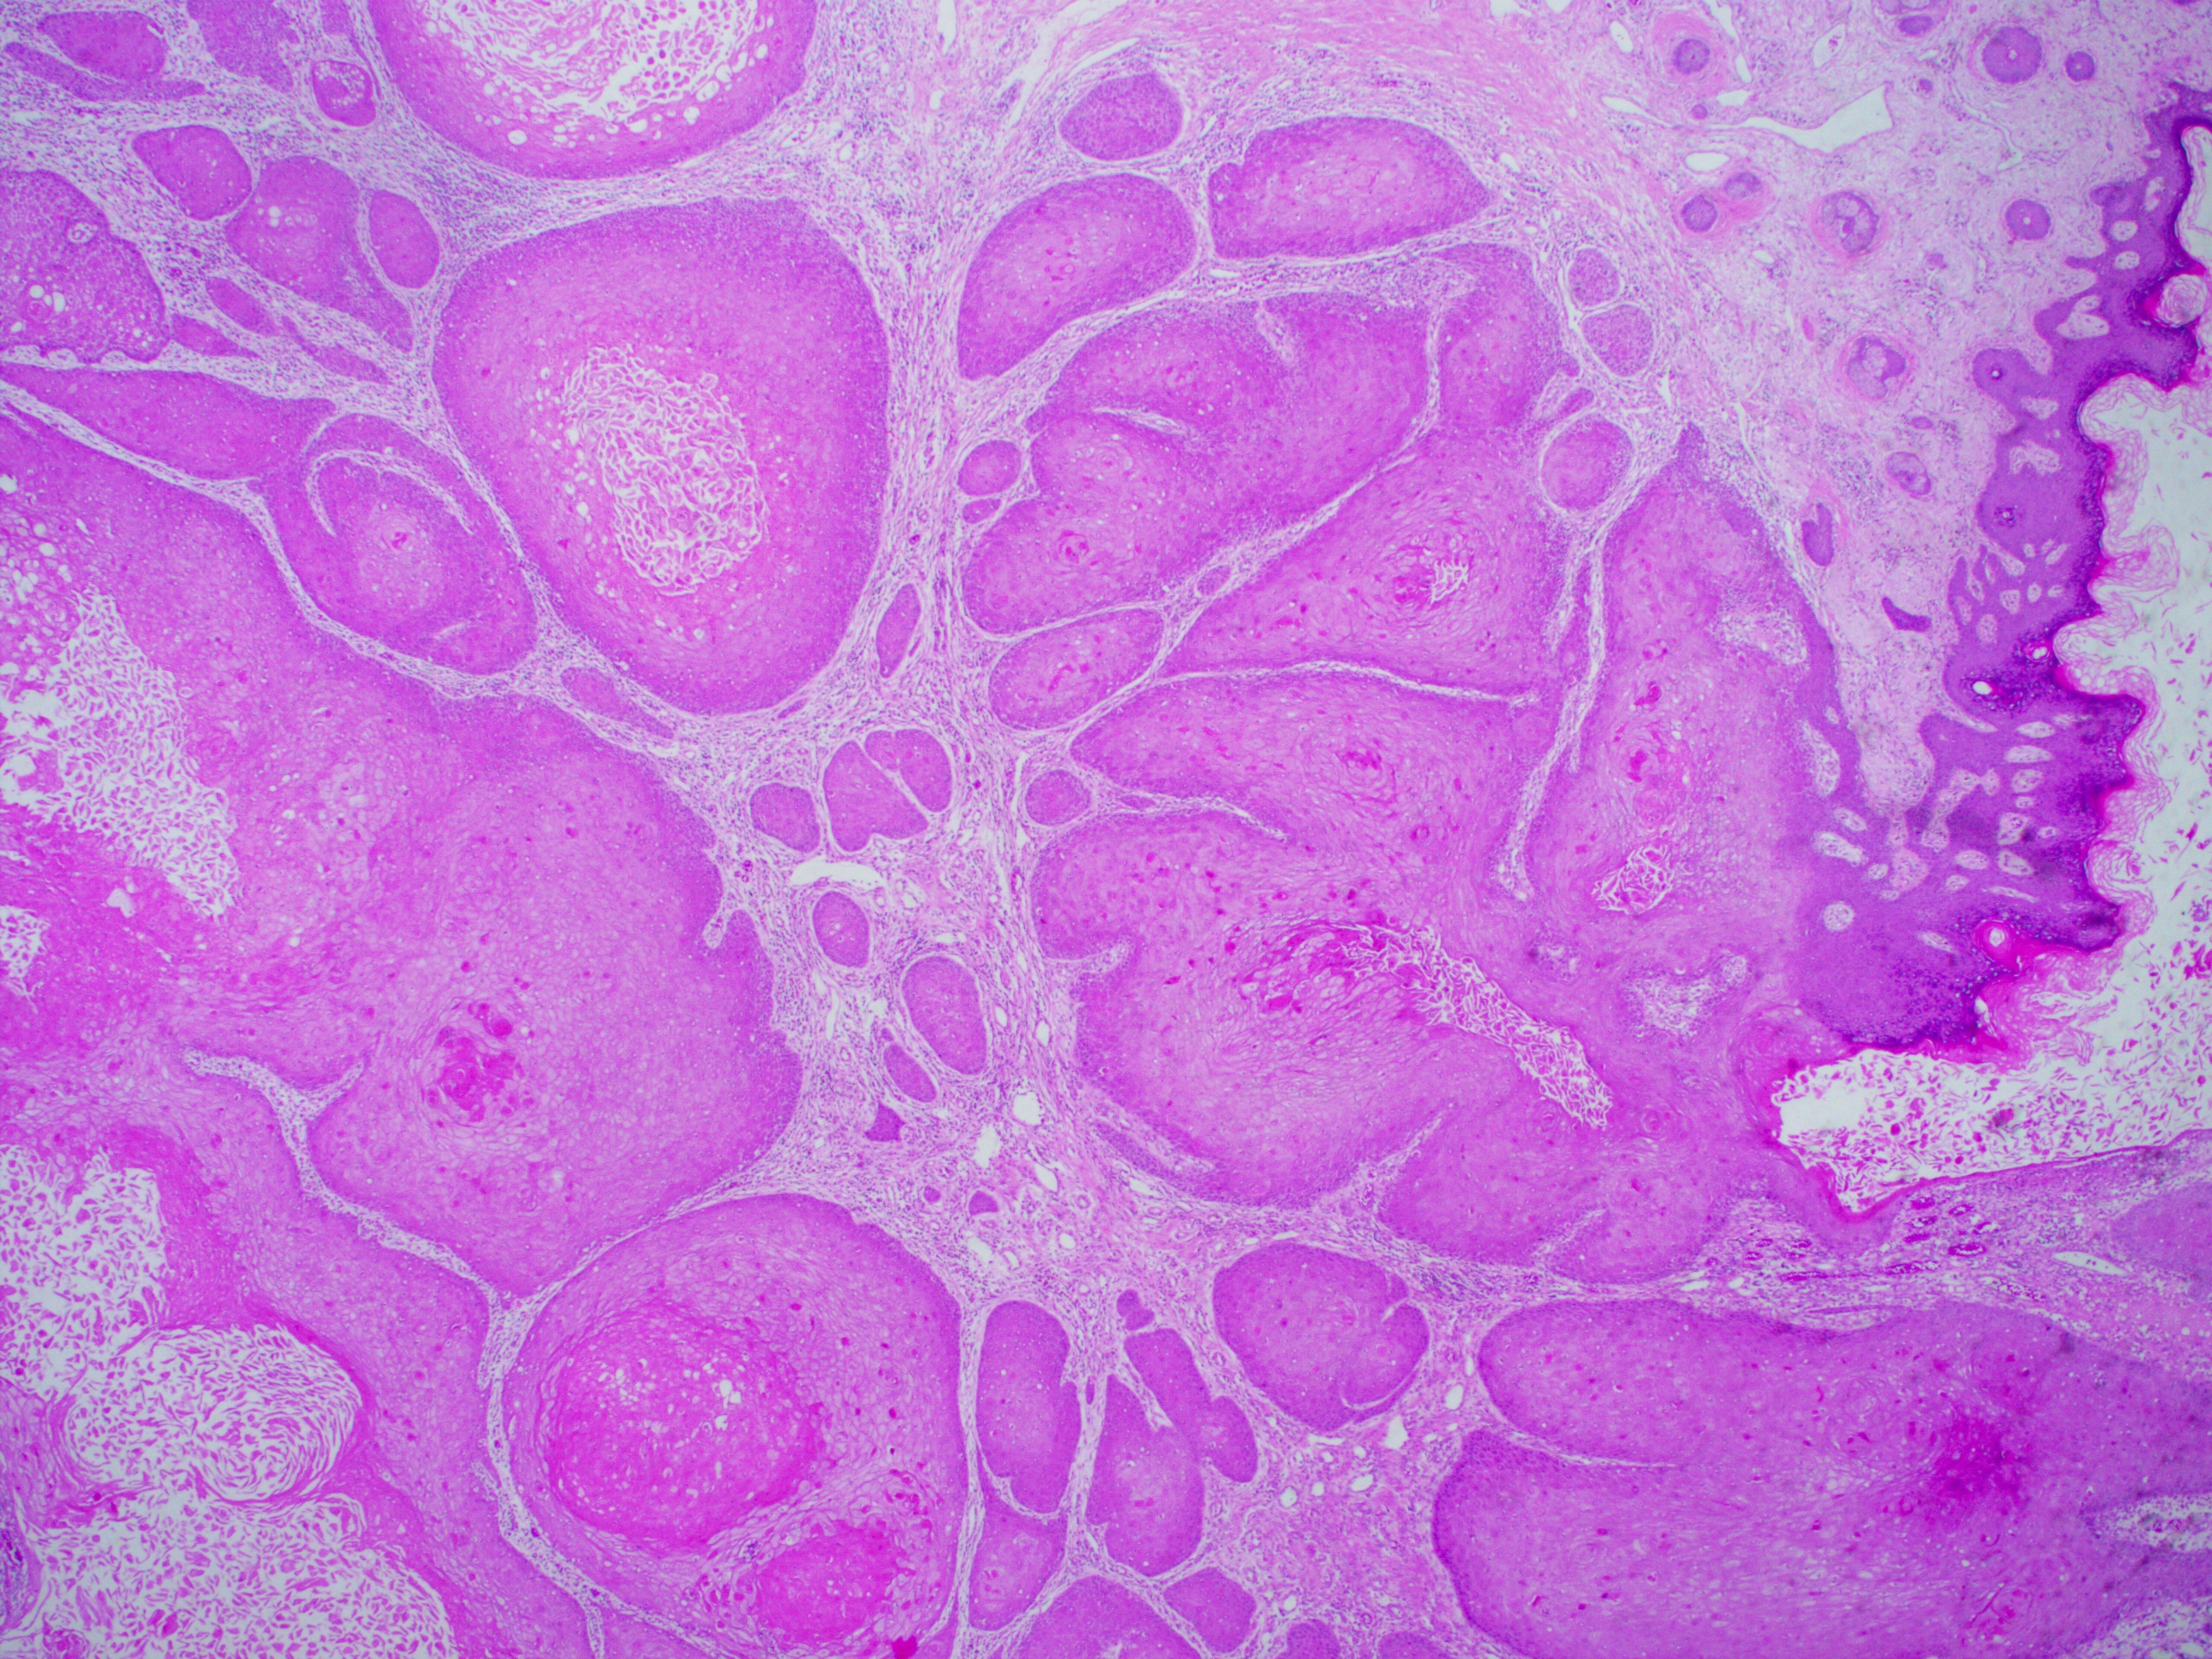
(H&E, ×20)
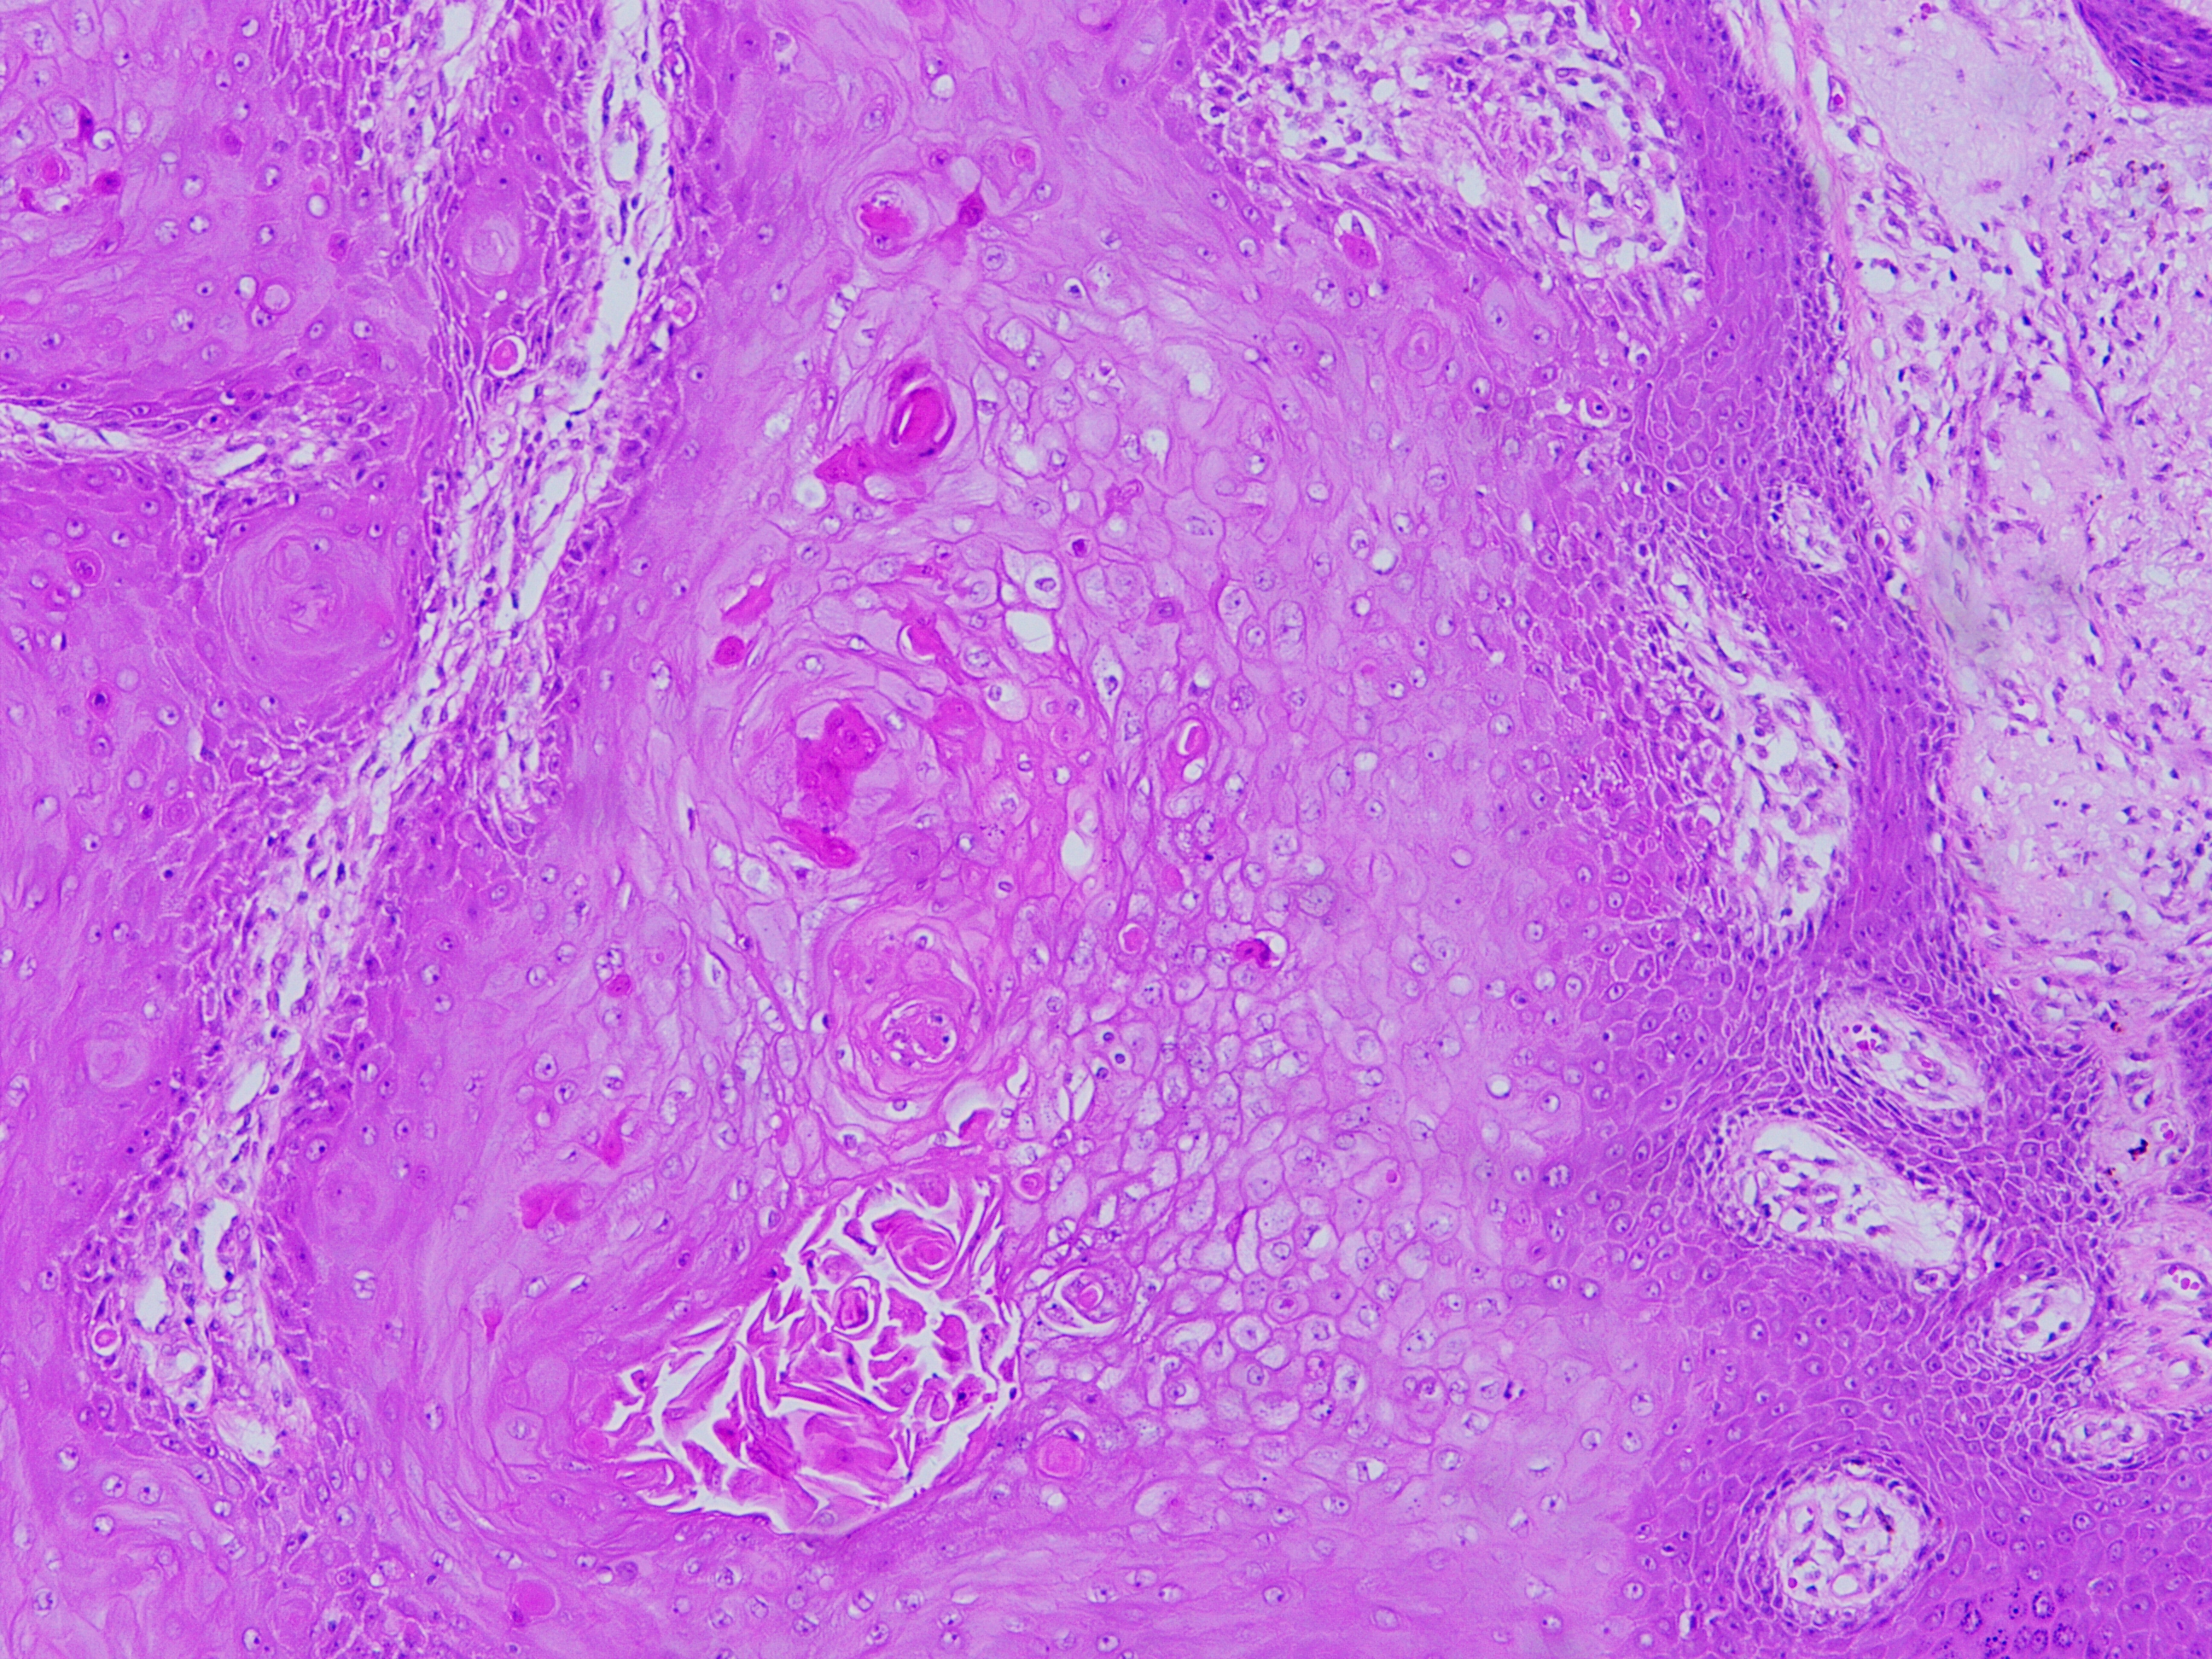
(H&E, ×100)
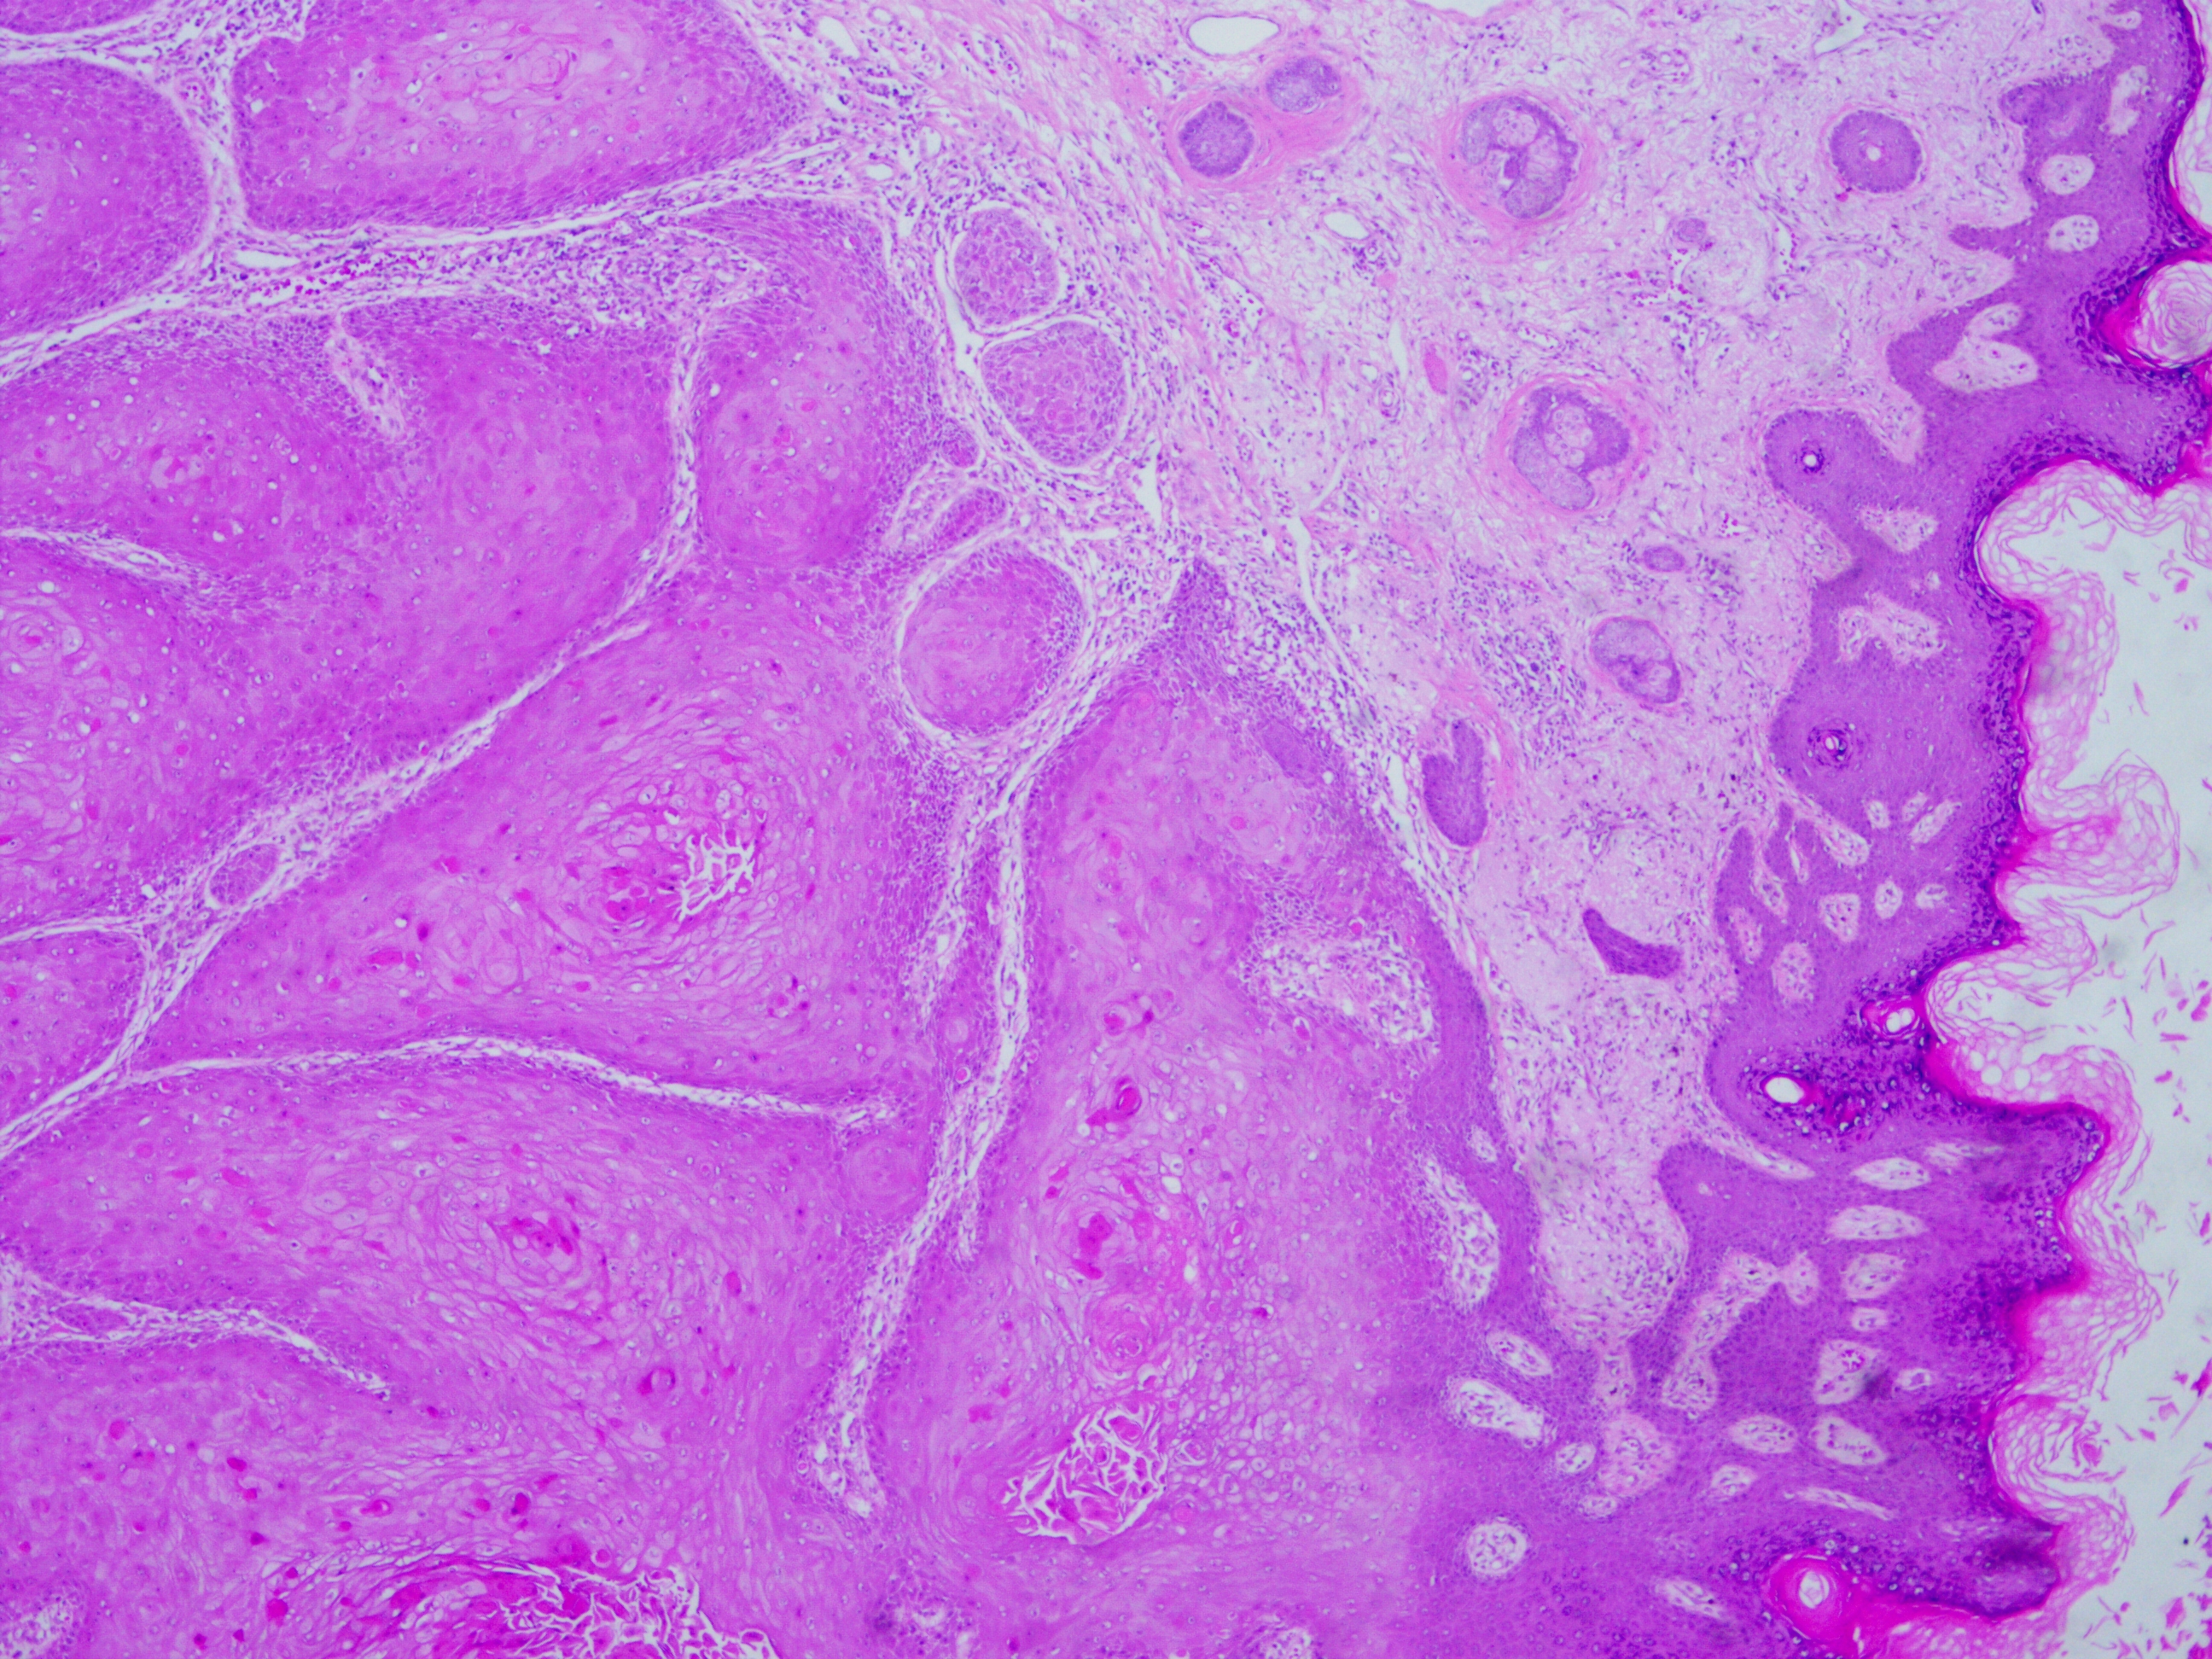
(H&E, ×40)
Histology of a lesion of the gingiva or jaw (H&E). The pathologist photographed the lesion.
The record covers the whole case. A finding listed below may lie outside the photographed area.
Pathology gave a diagnosis of well differentiated oral squamous cell carcinoma. The record shows no perineural invasion (PNI) or vascular invasion. The record gives the resection margin as clear of tumor.